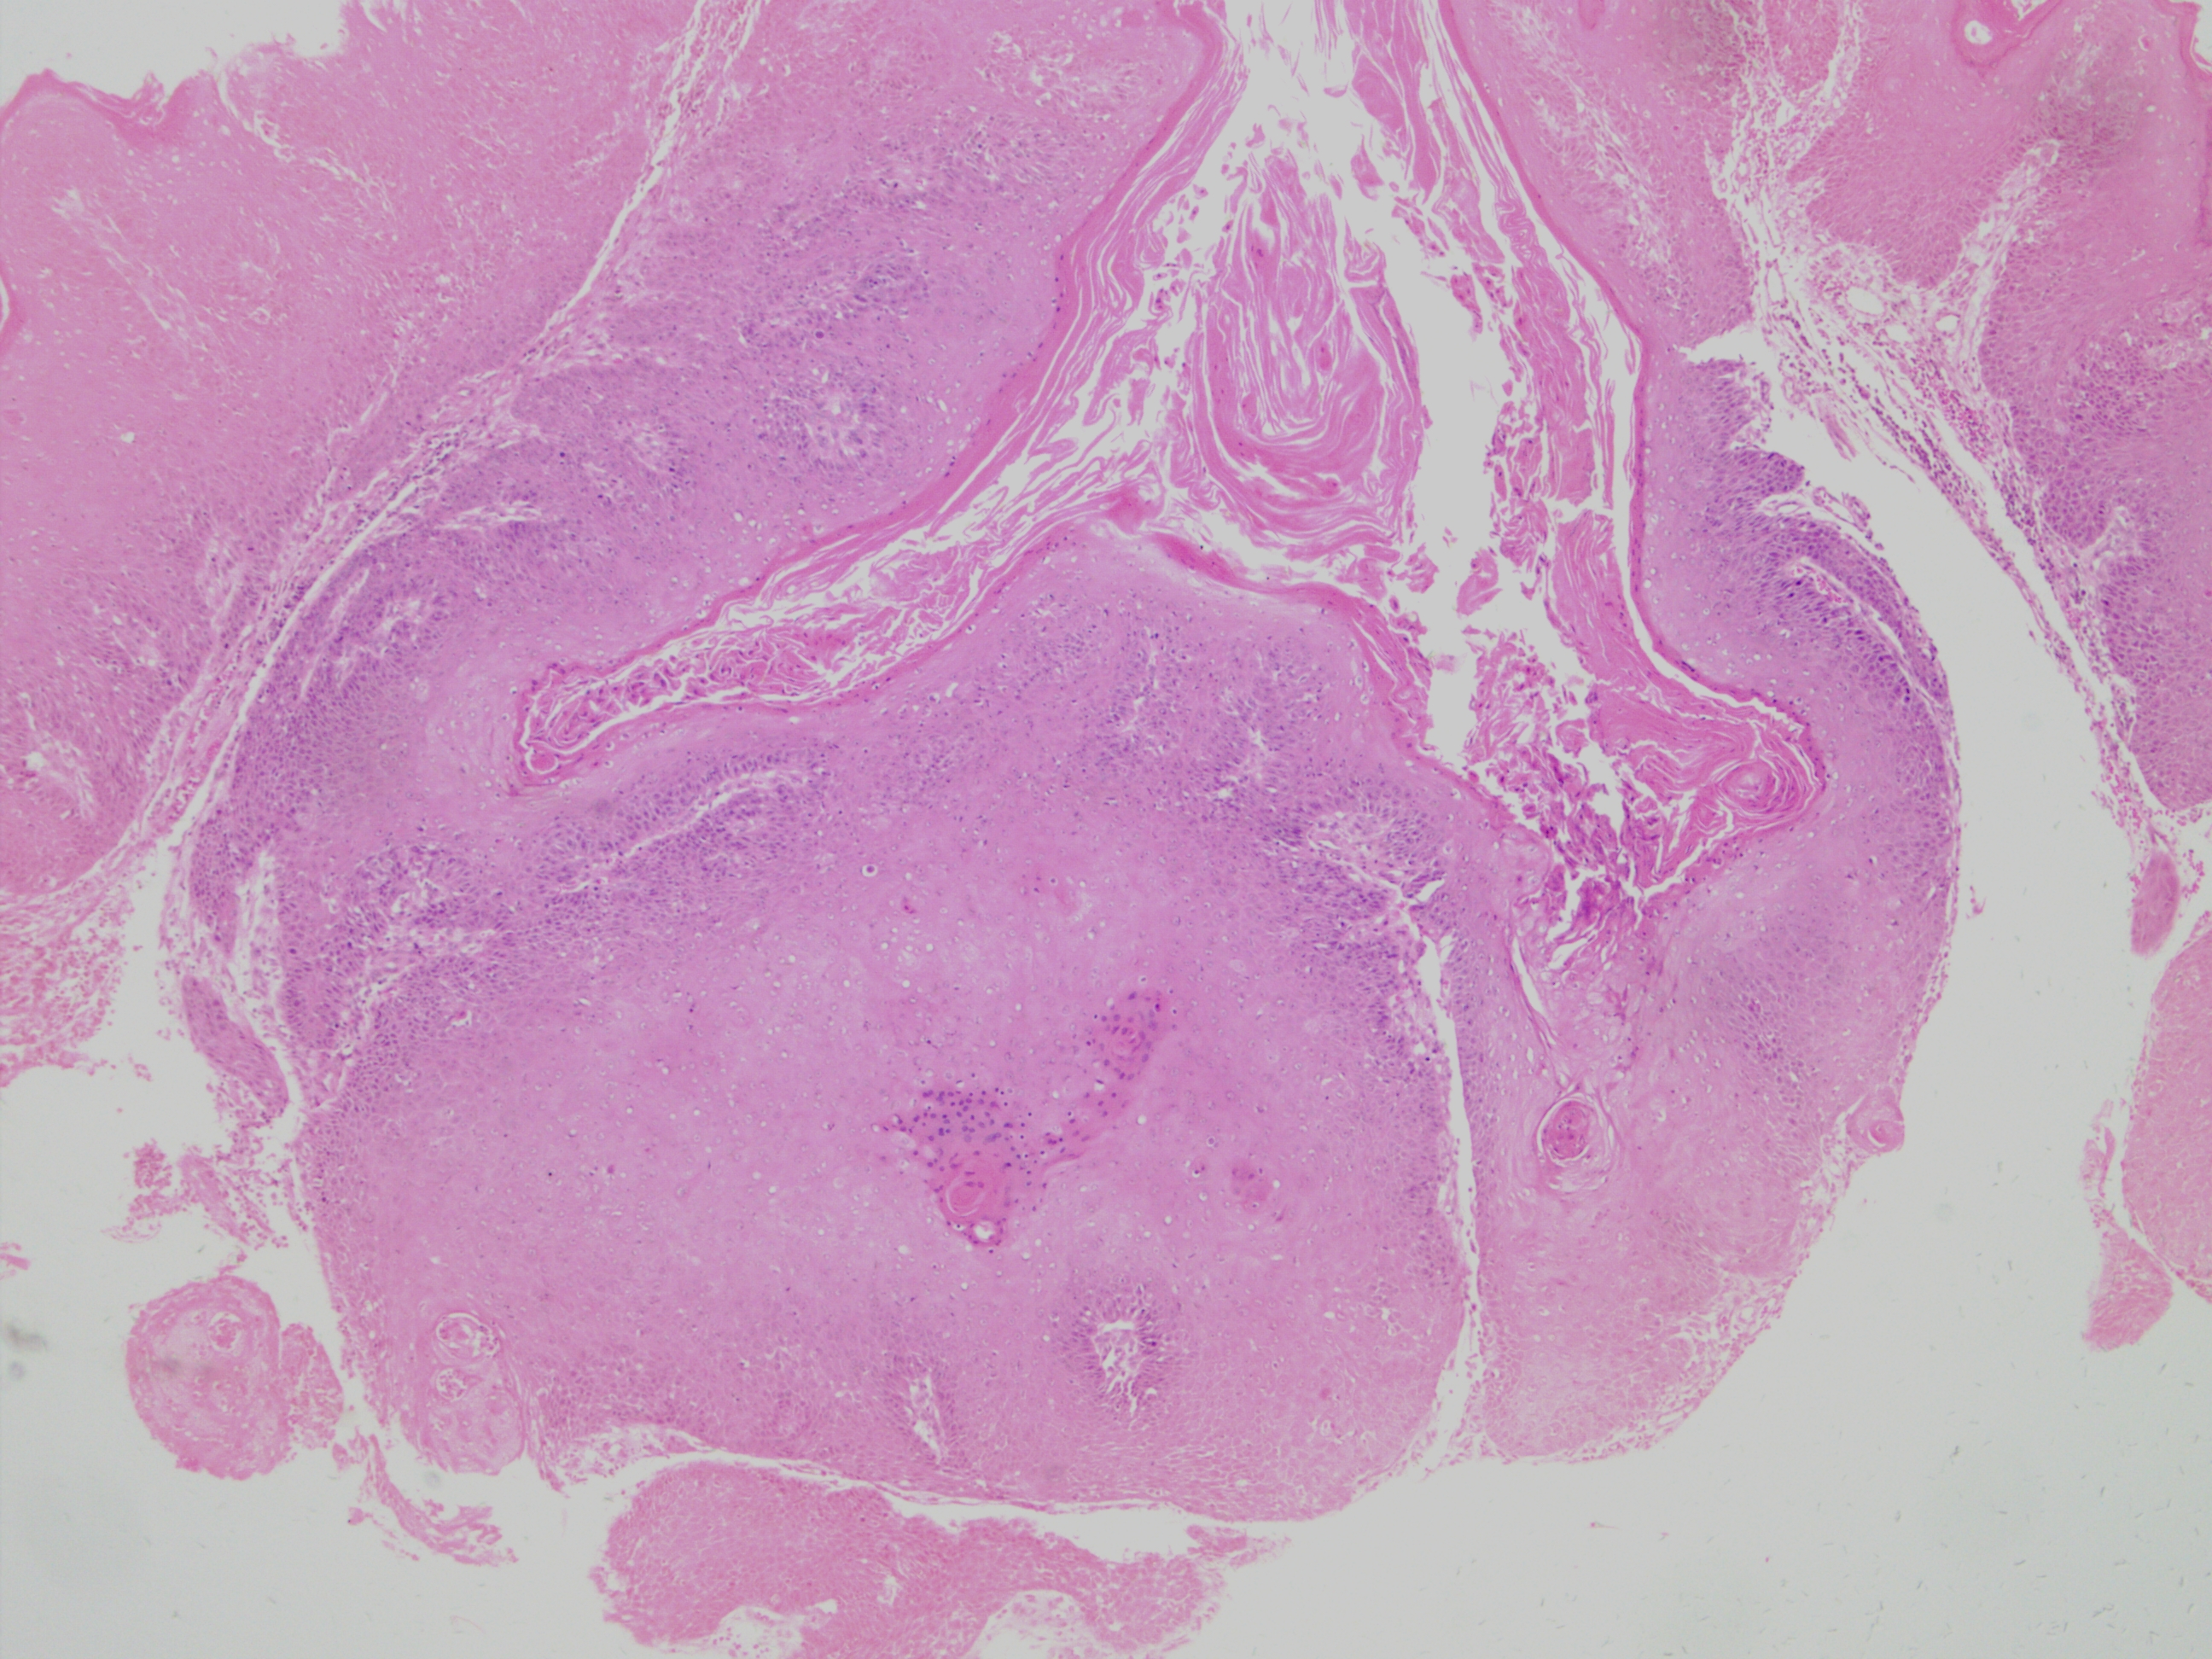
View 1: original magnification x40.
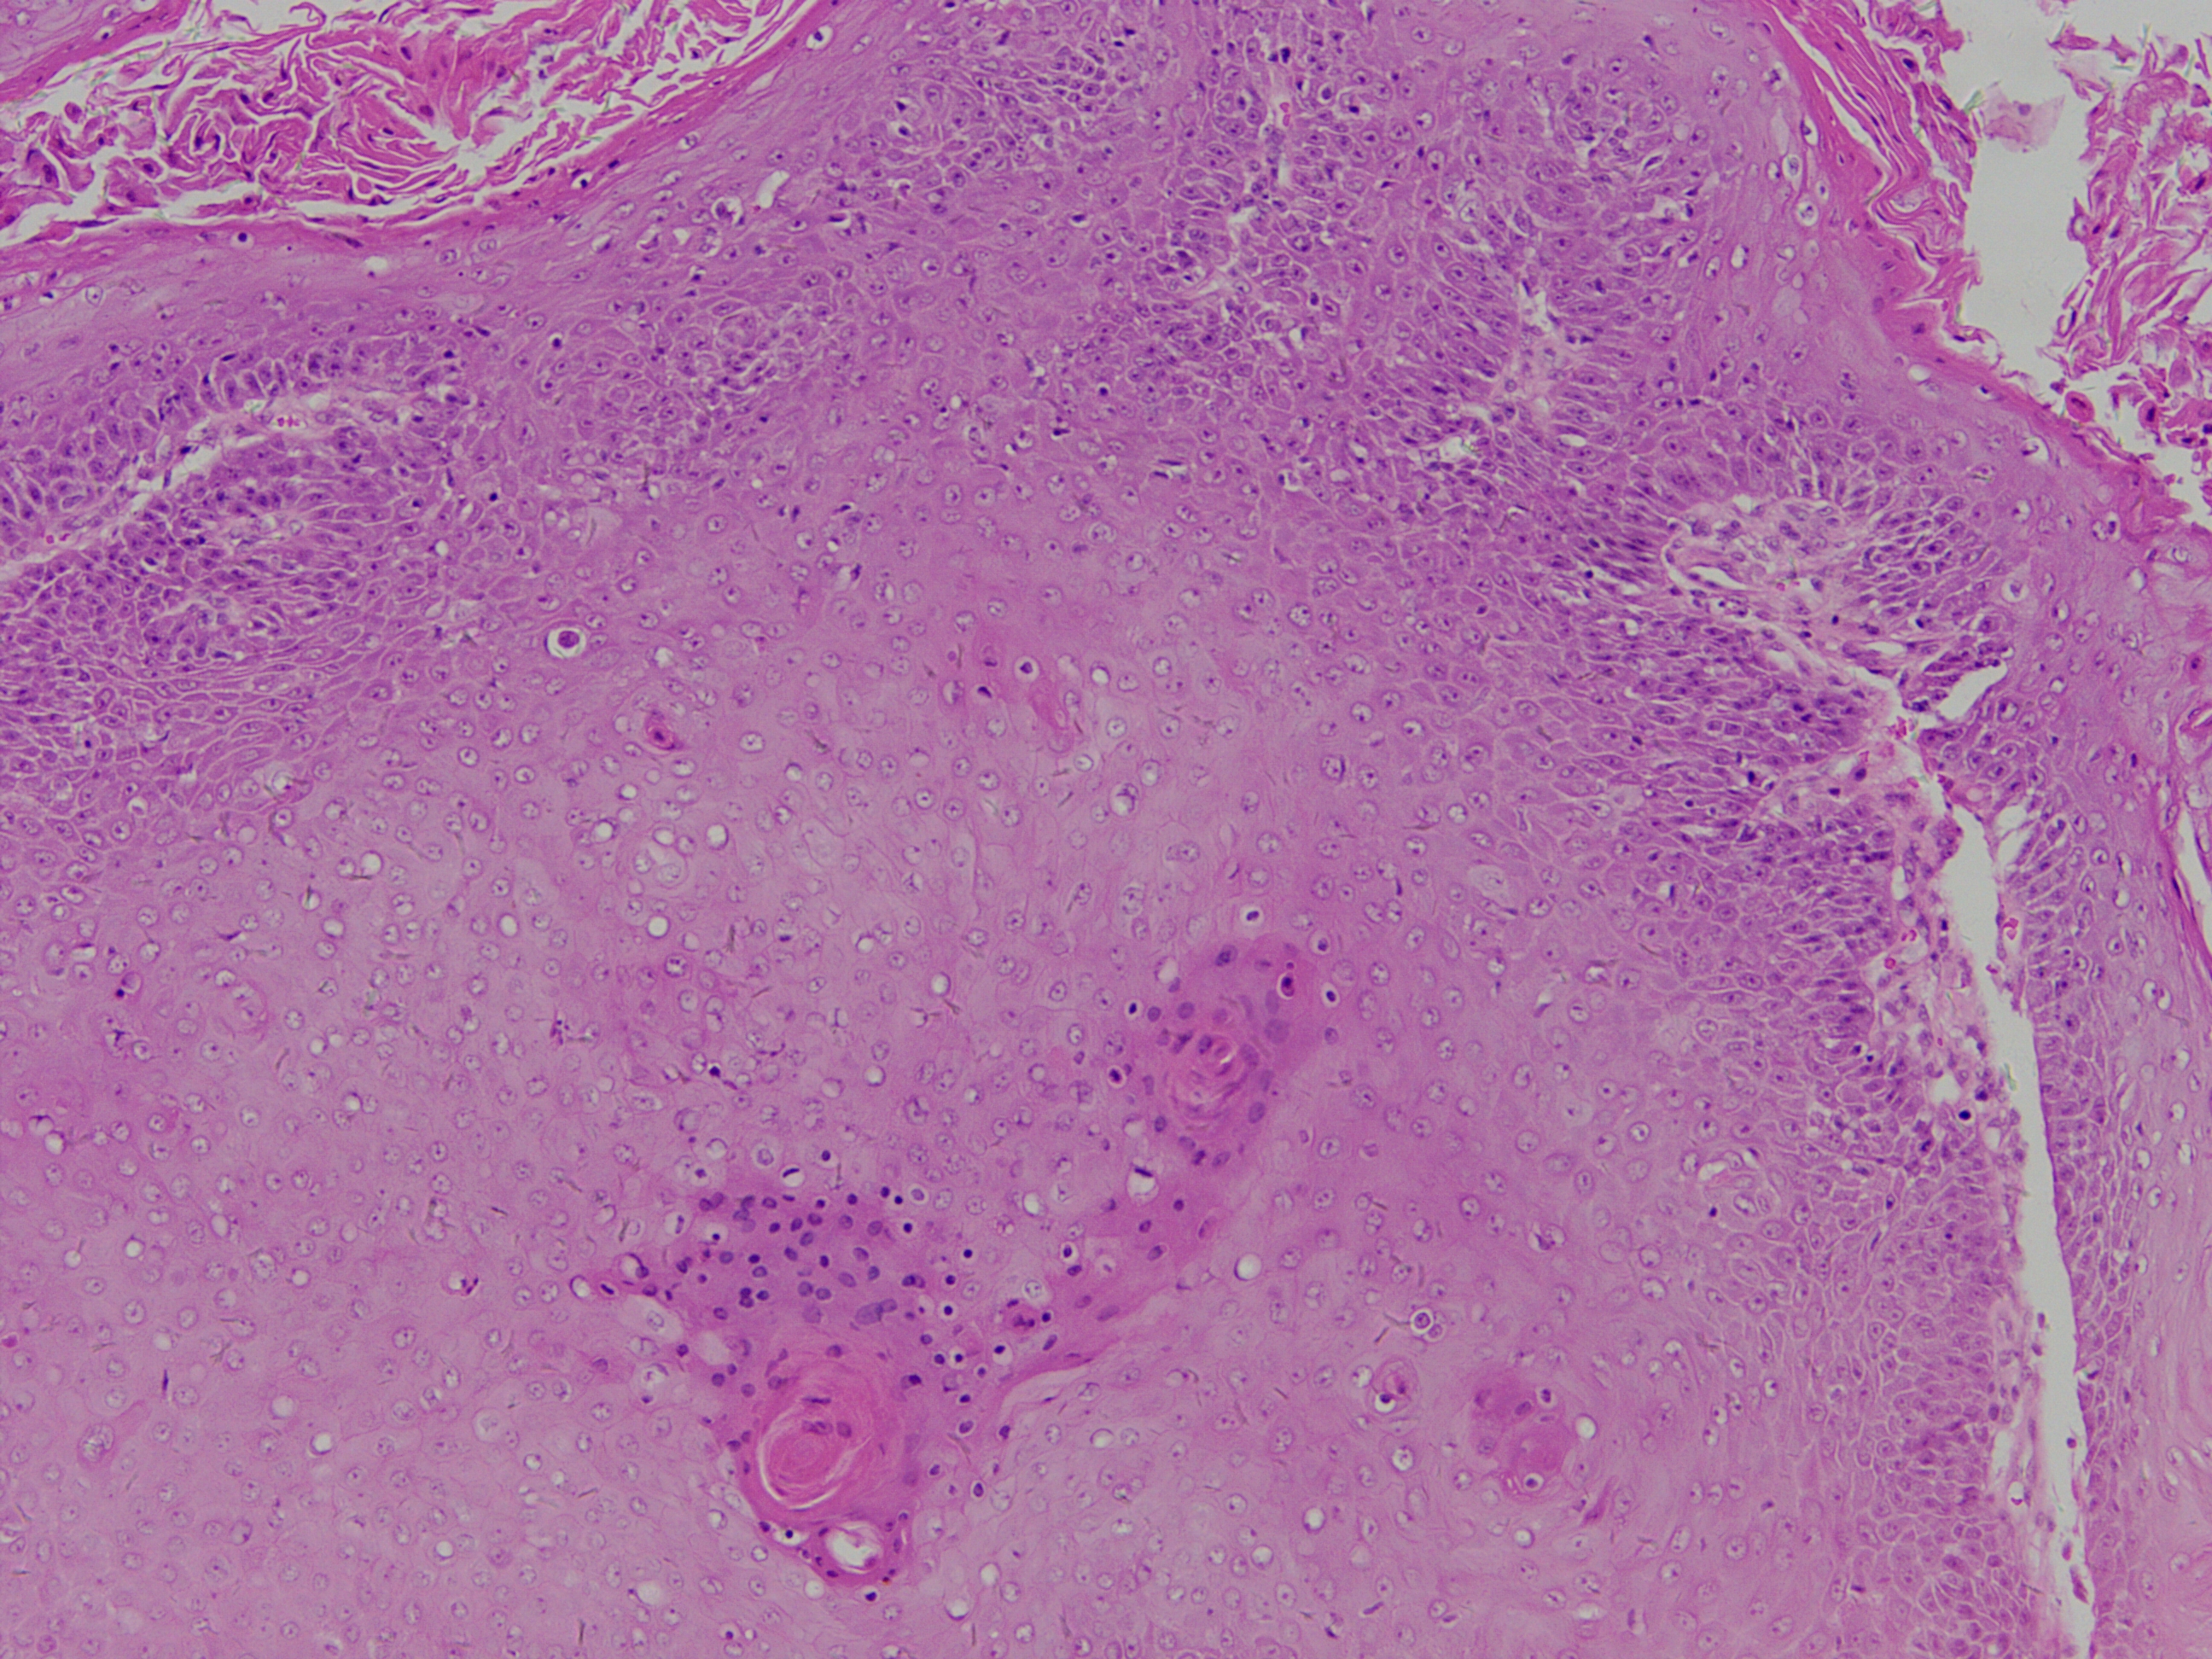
View 2: original magnification x100.
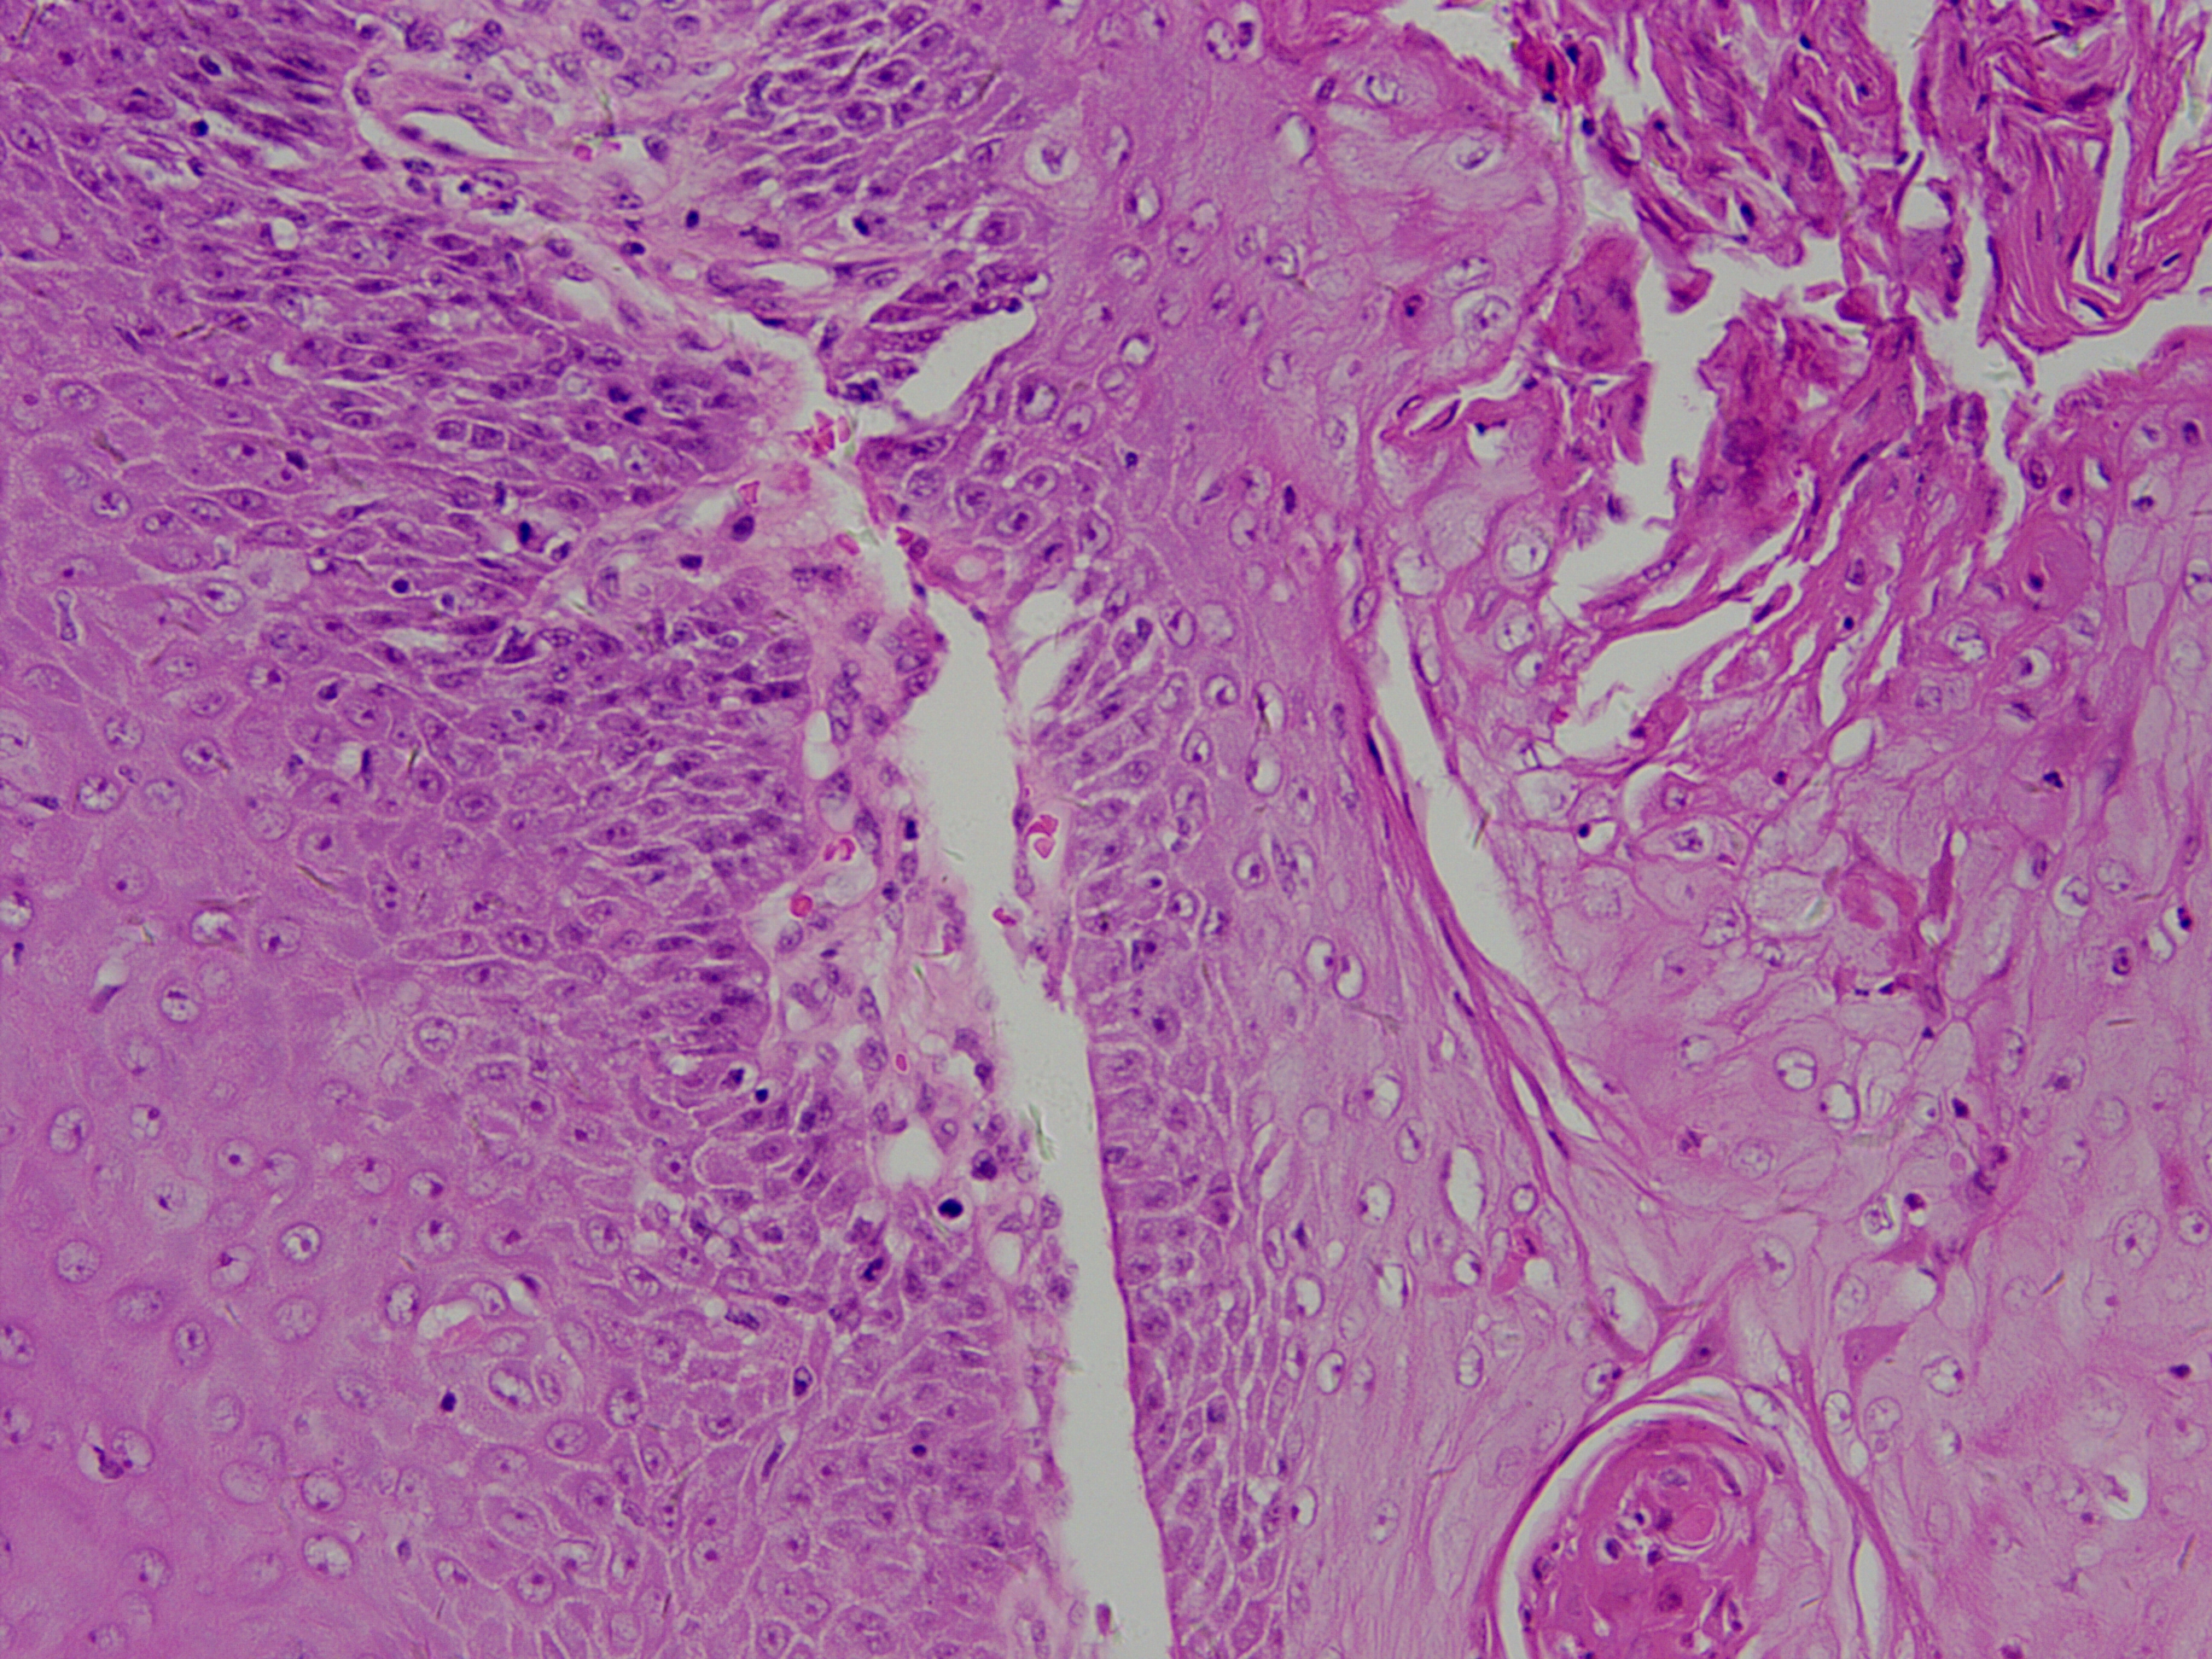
View 3: original magnification x200.
Formalin-fixed, paraffin-embedded tissue from the gingiva or jaw, stained with H&E; three microscope photos from the lesion.
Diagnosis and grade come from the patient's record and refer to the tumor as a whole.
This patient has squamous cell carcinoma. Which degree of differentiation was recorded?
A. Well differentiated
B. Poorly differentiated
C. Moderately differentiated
Well differentiated (option A).